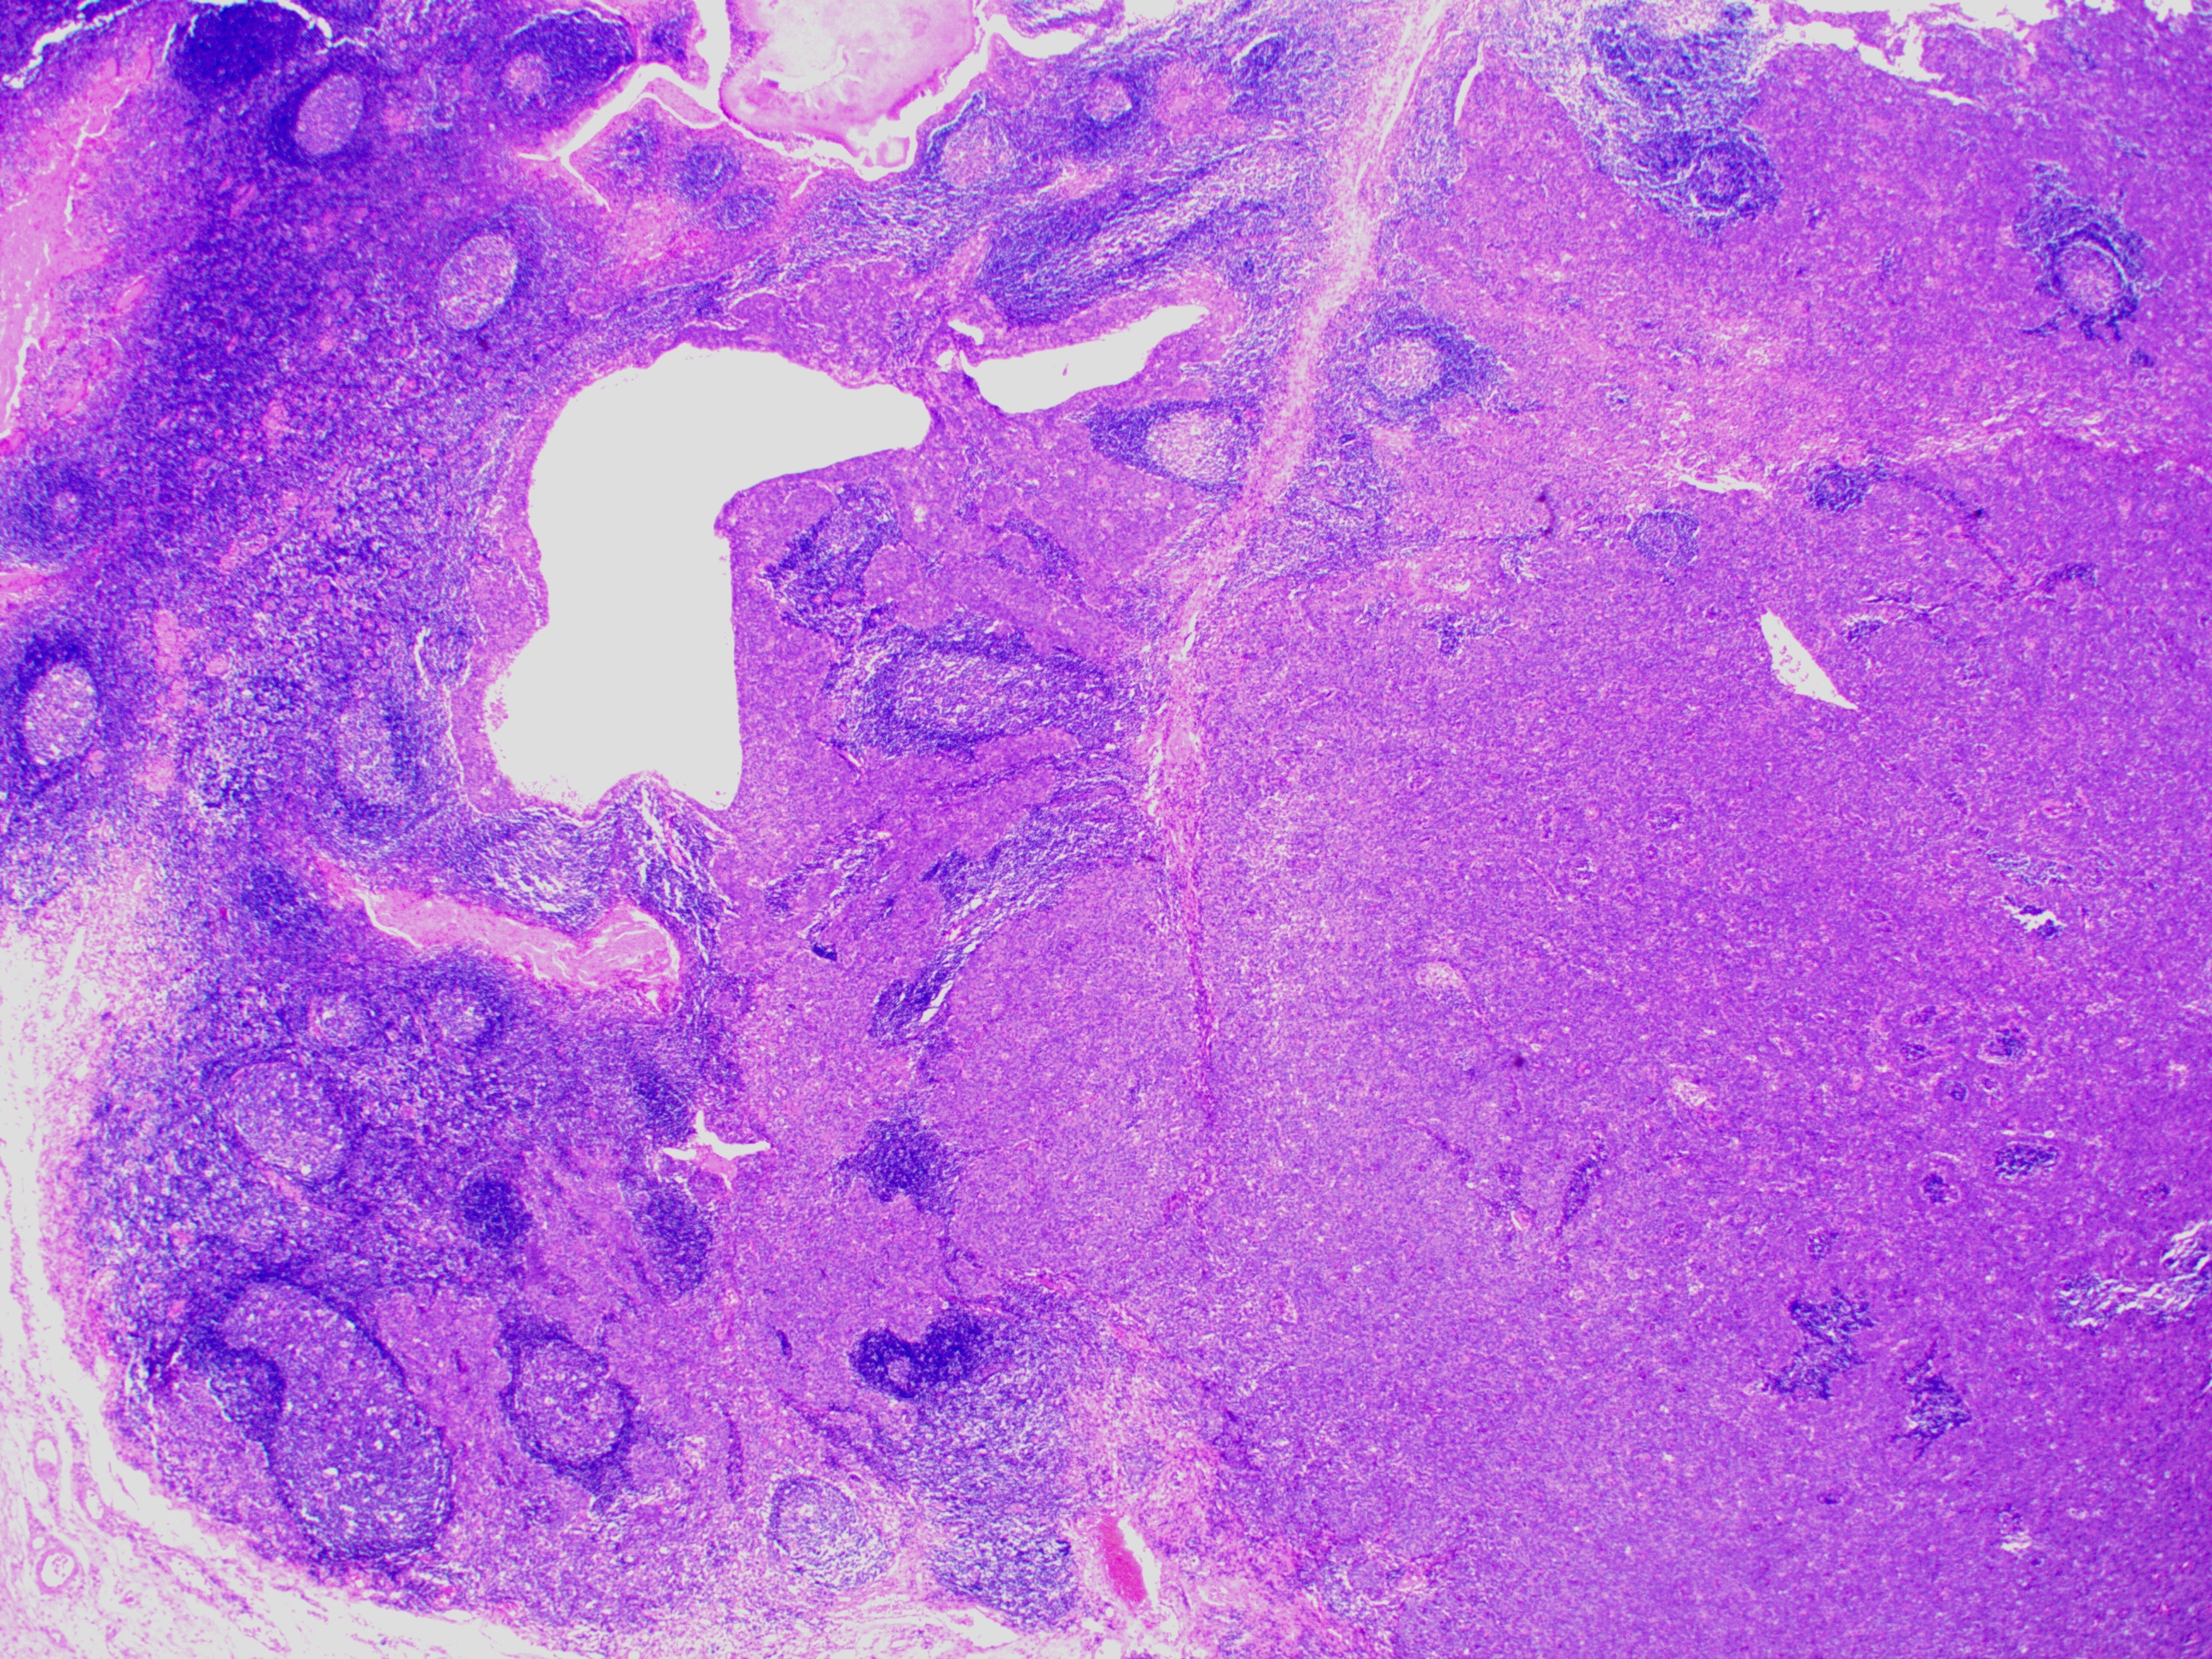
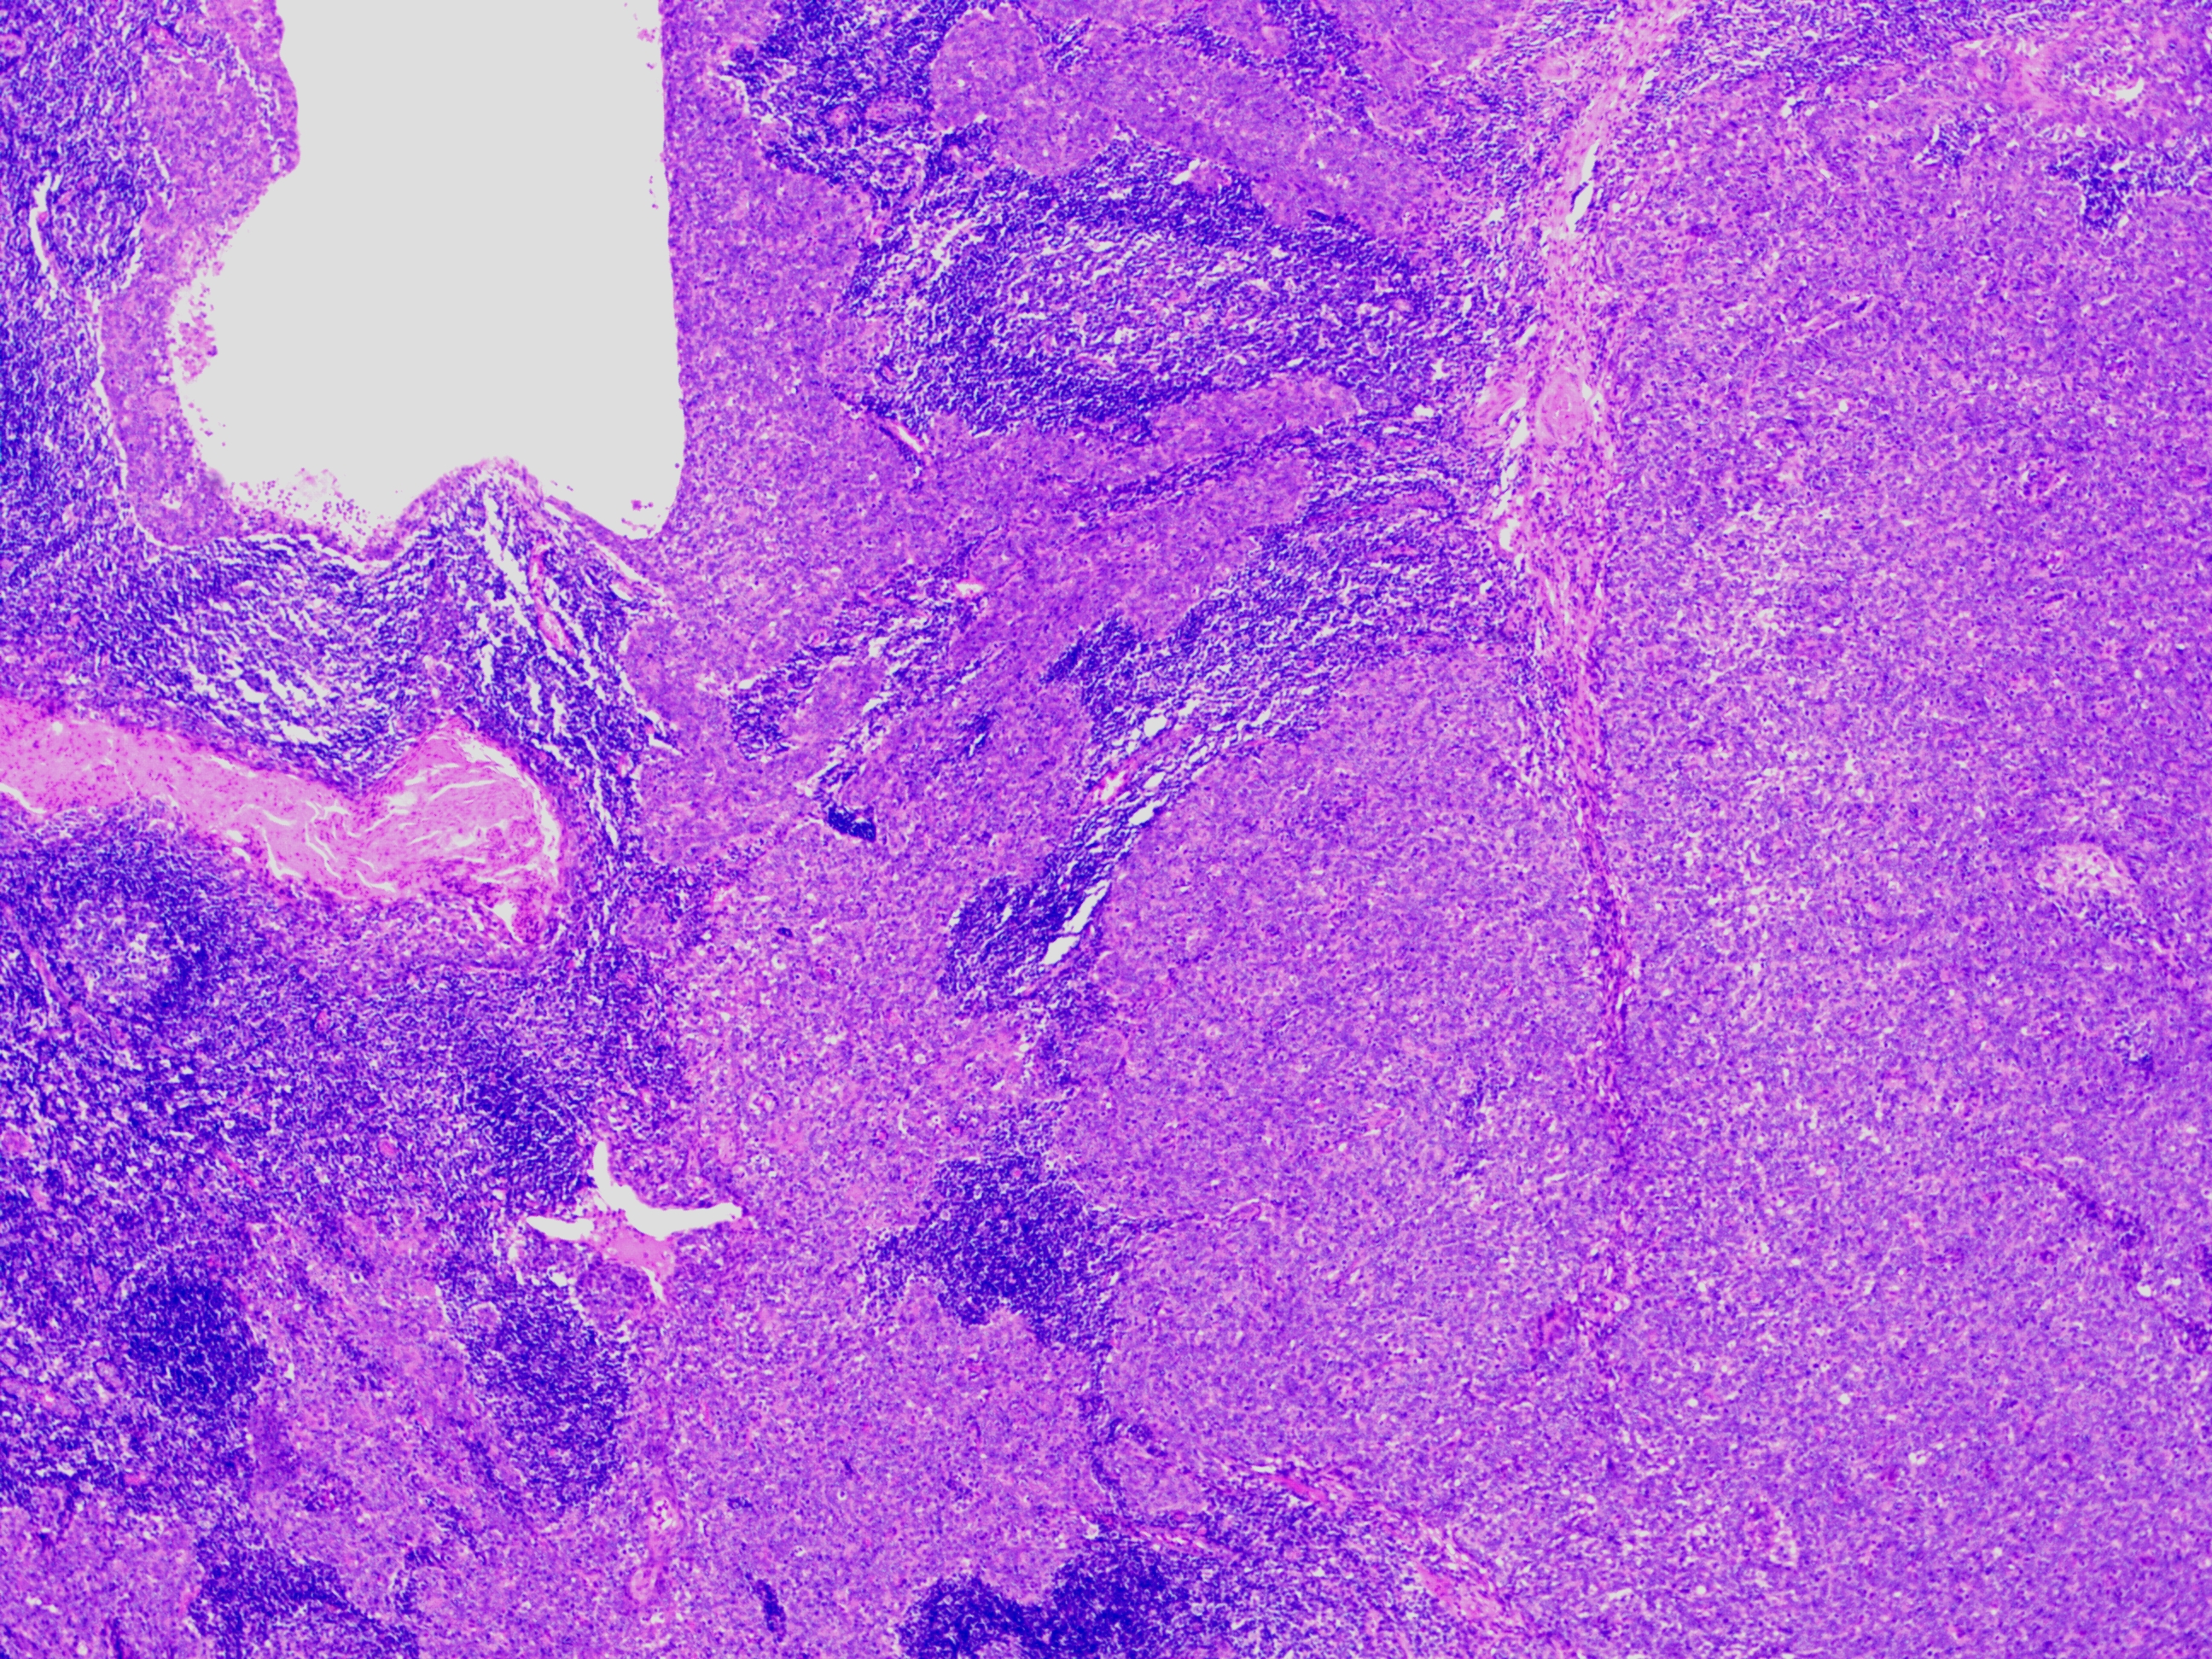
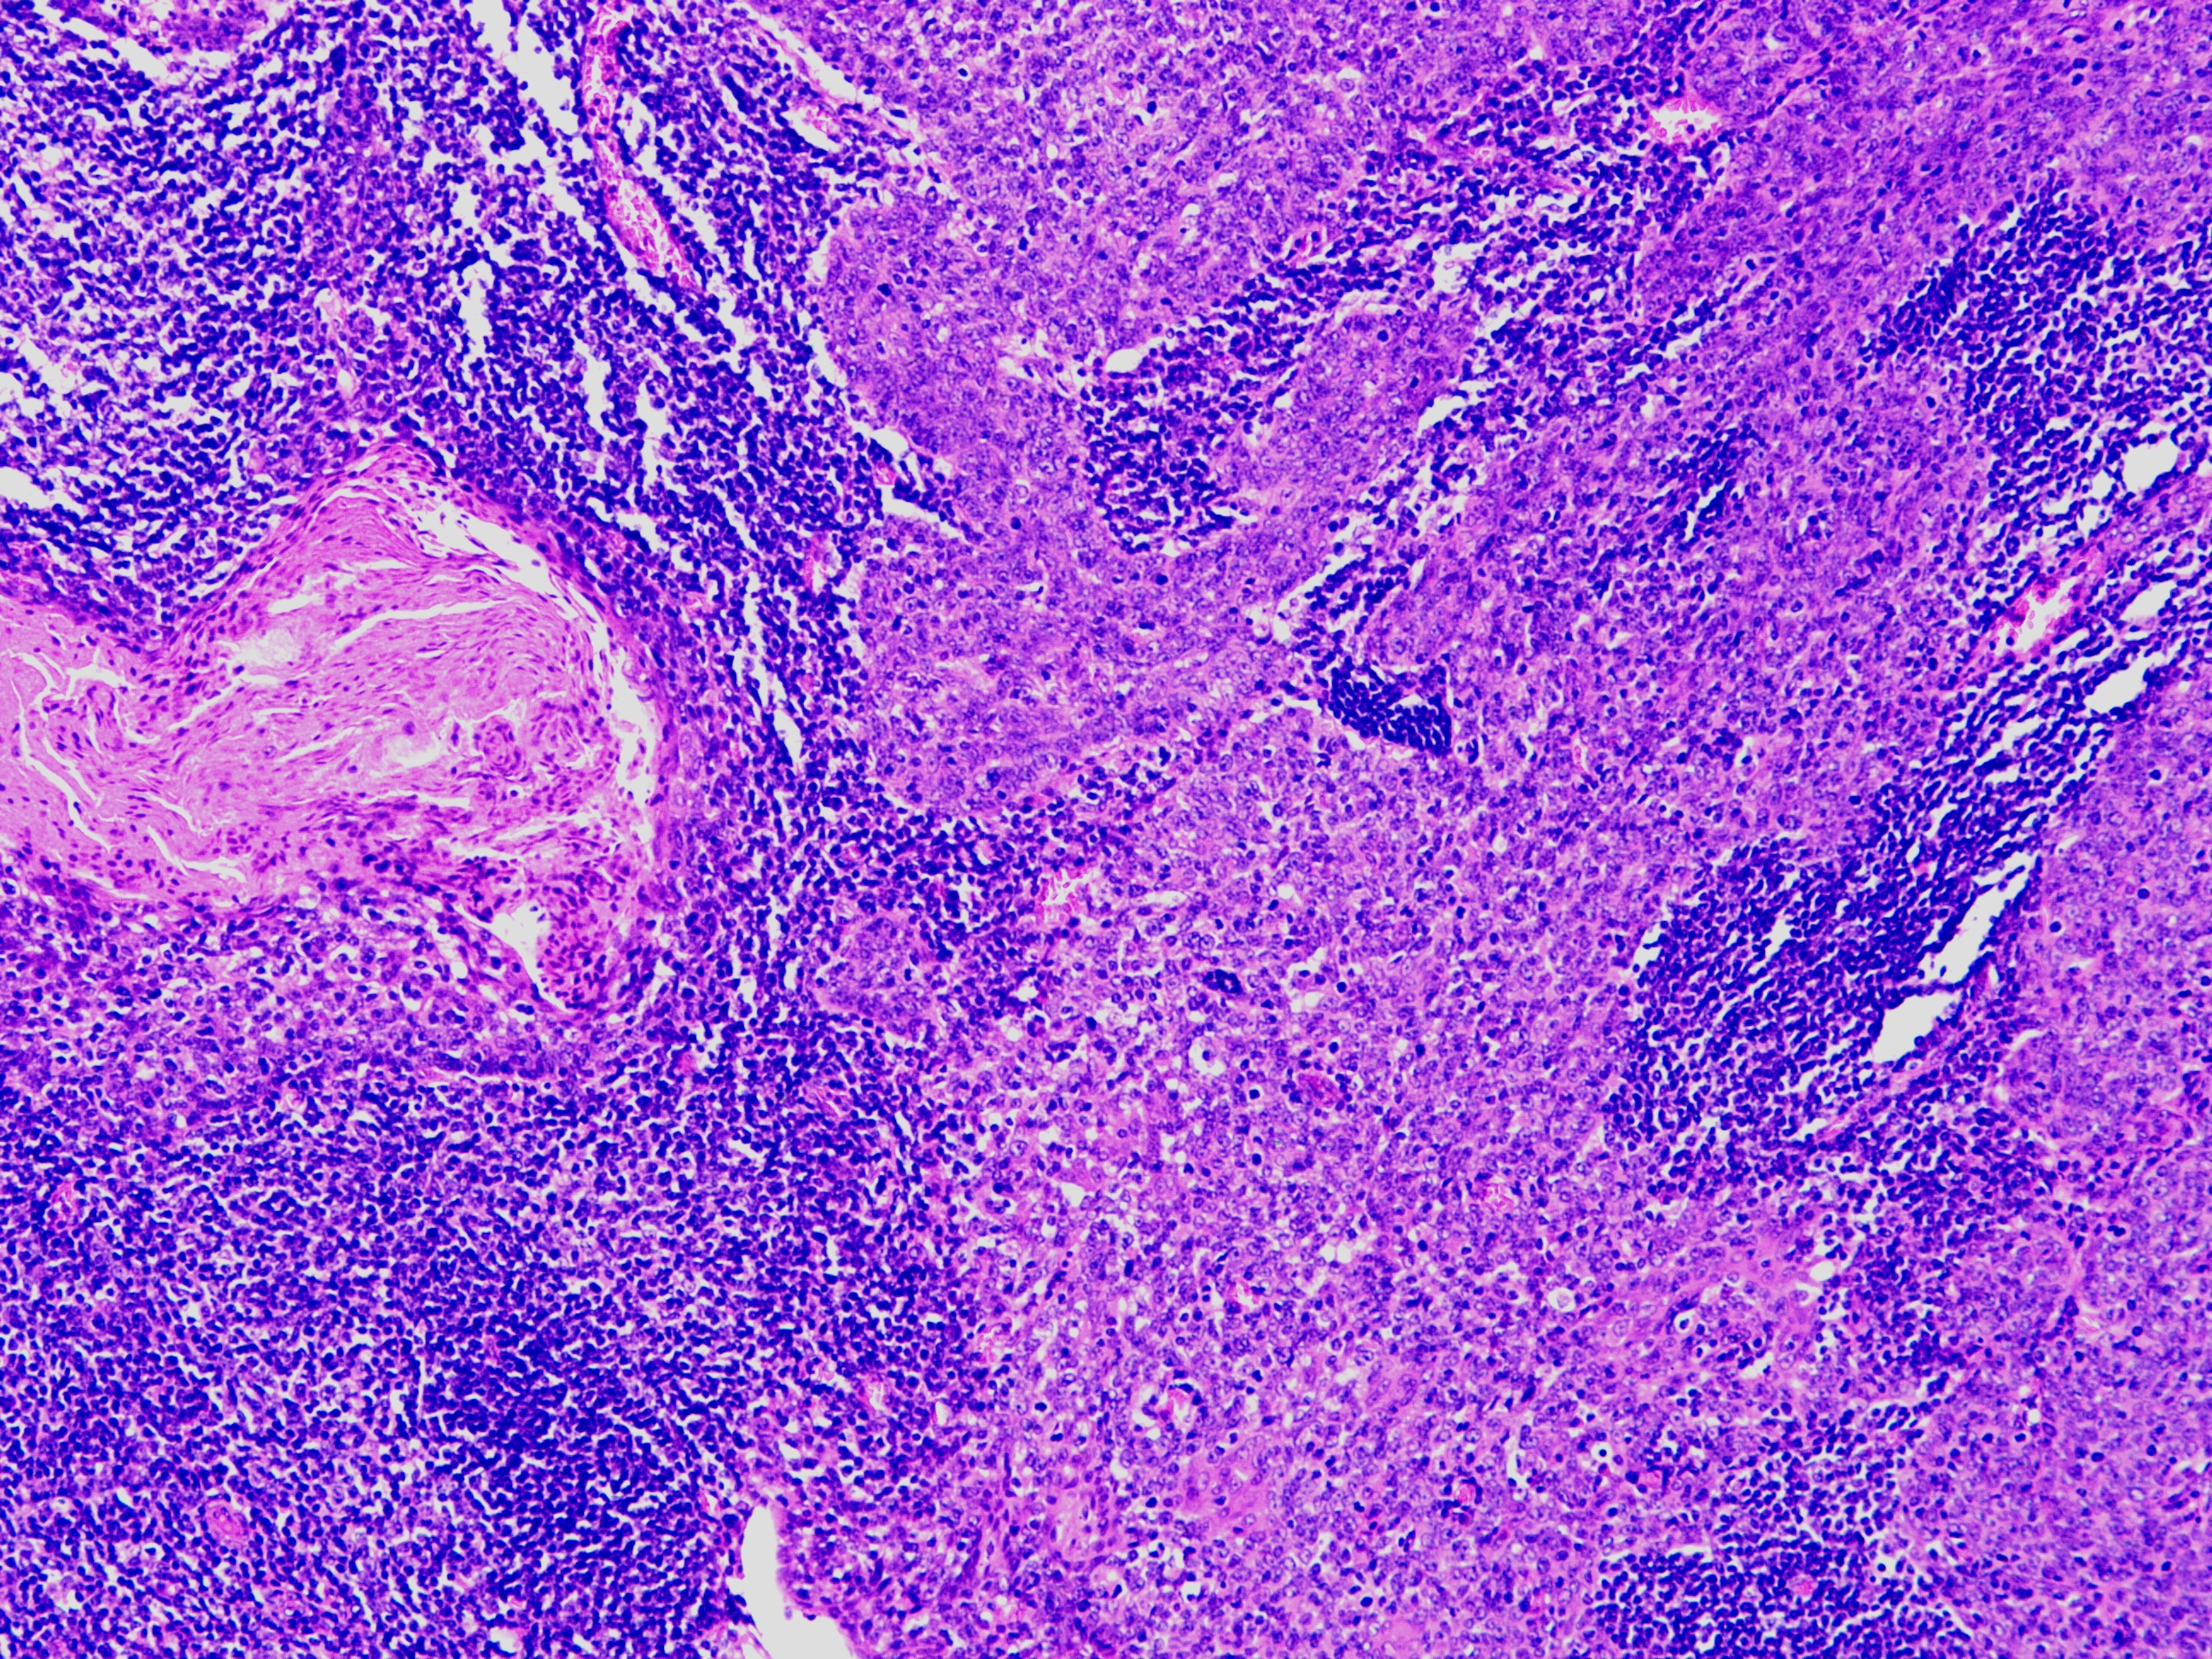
Hematoxylin and eosin section from the oropharynx or palate, with the central part of the tumor photographed through the microscope at ×20, ×40 and ×100, in that order.
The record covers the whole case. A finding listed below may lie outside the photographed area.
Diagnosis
Poorly differentiated squamous cell carcinoma (G3).
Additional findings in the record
The record notes lymph node metastasis. There is no record of perineural invasion or vascular invasion. The resection margin was clear of tumor.